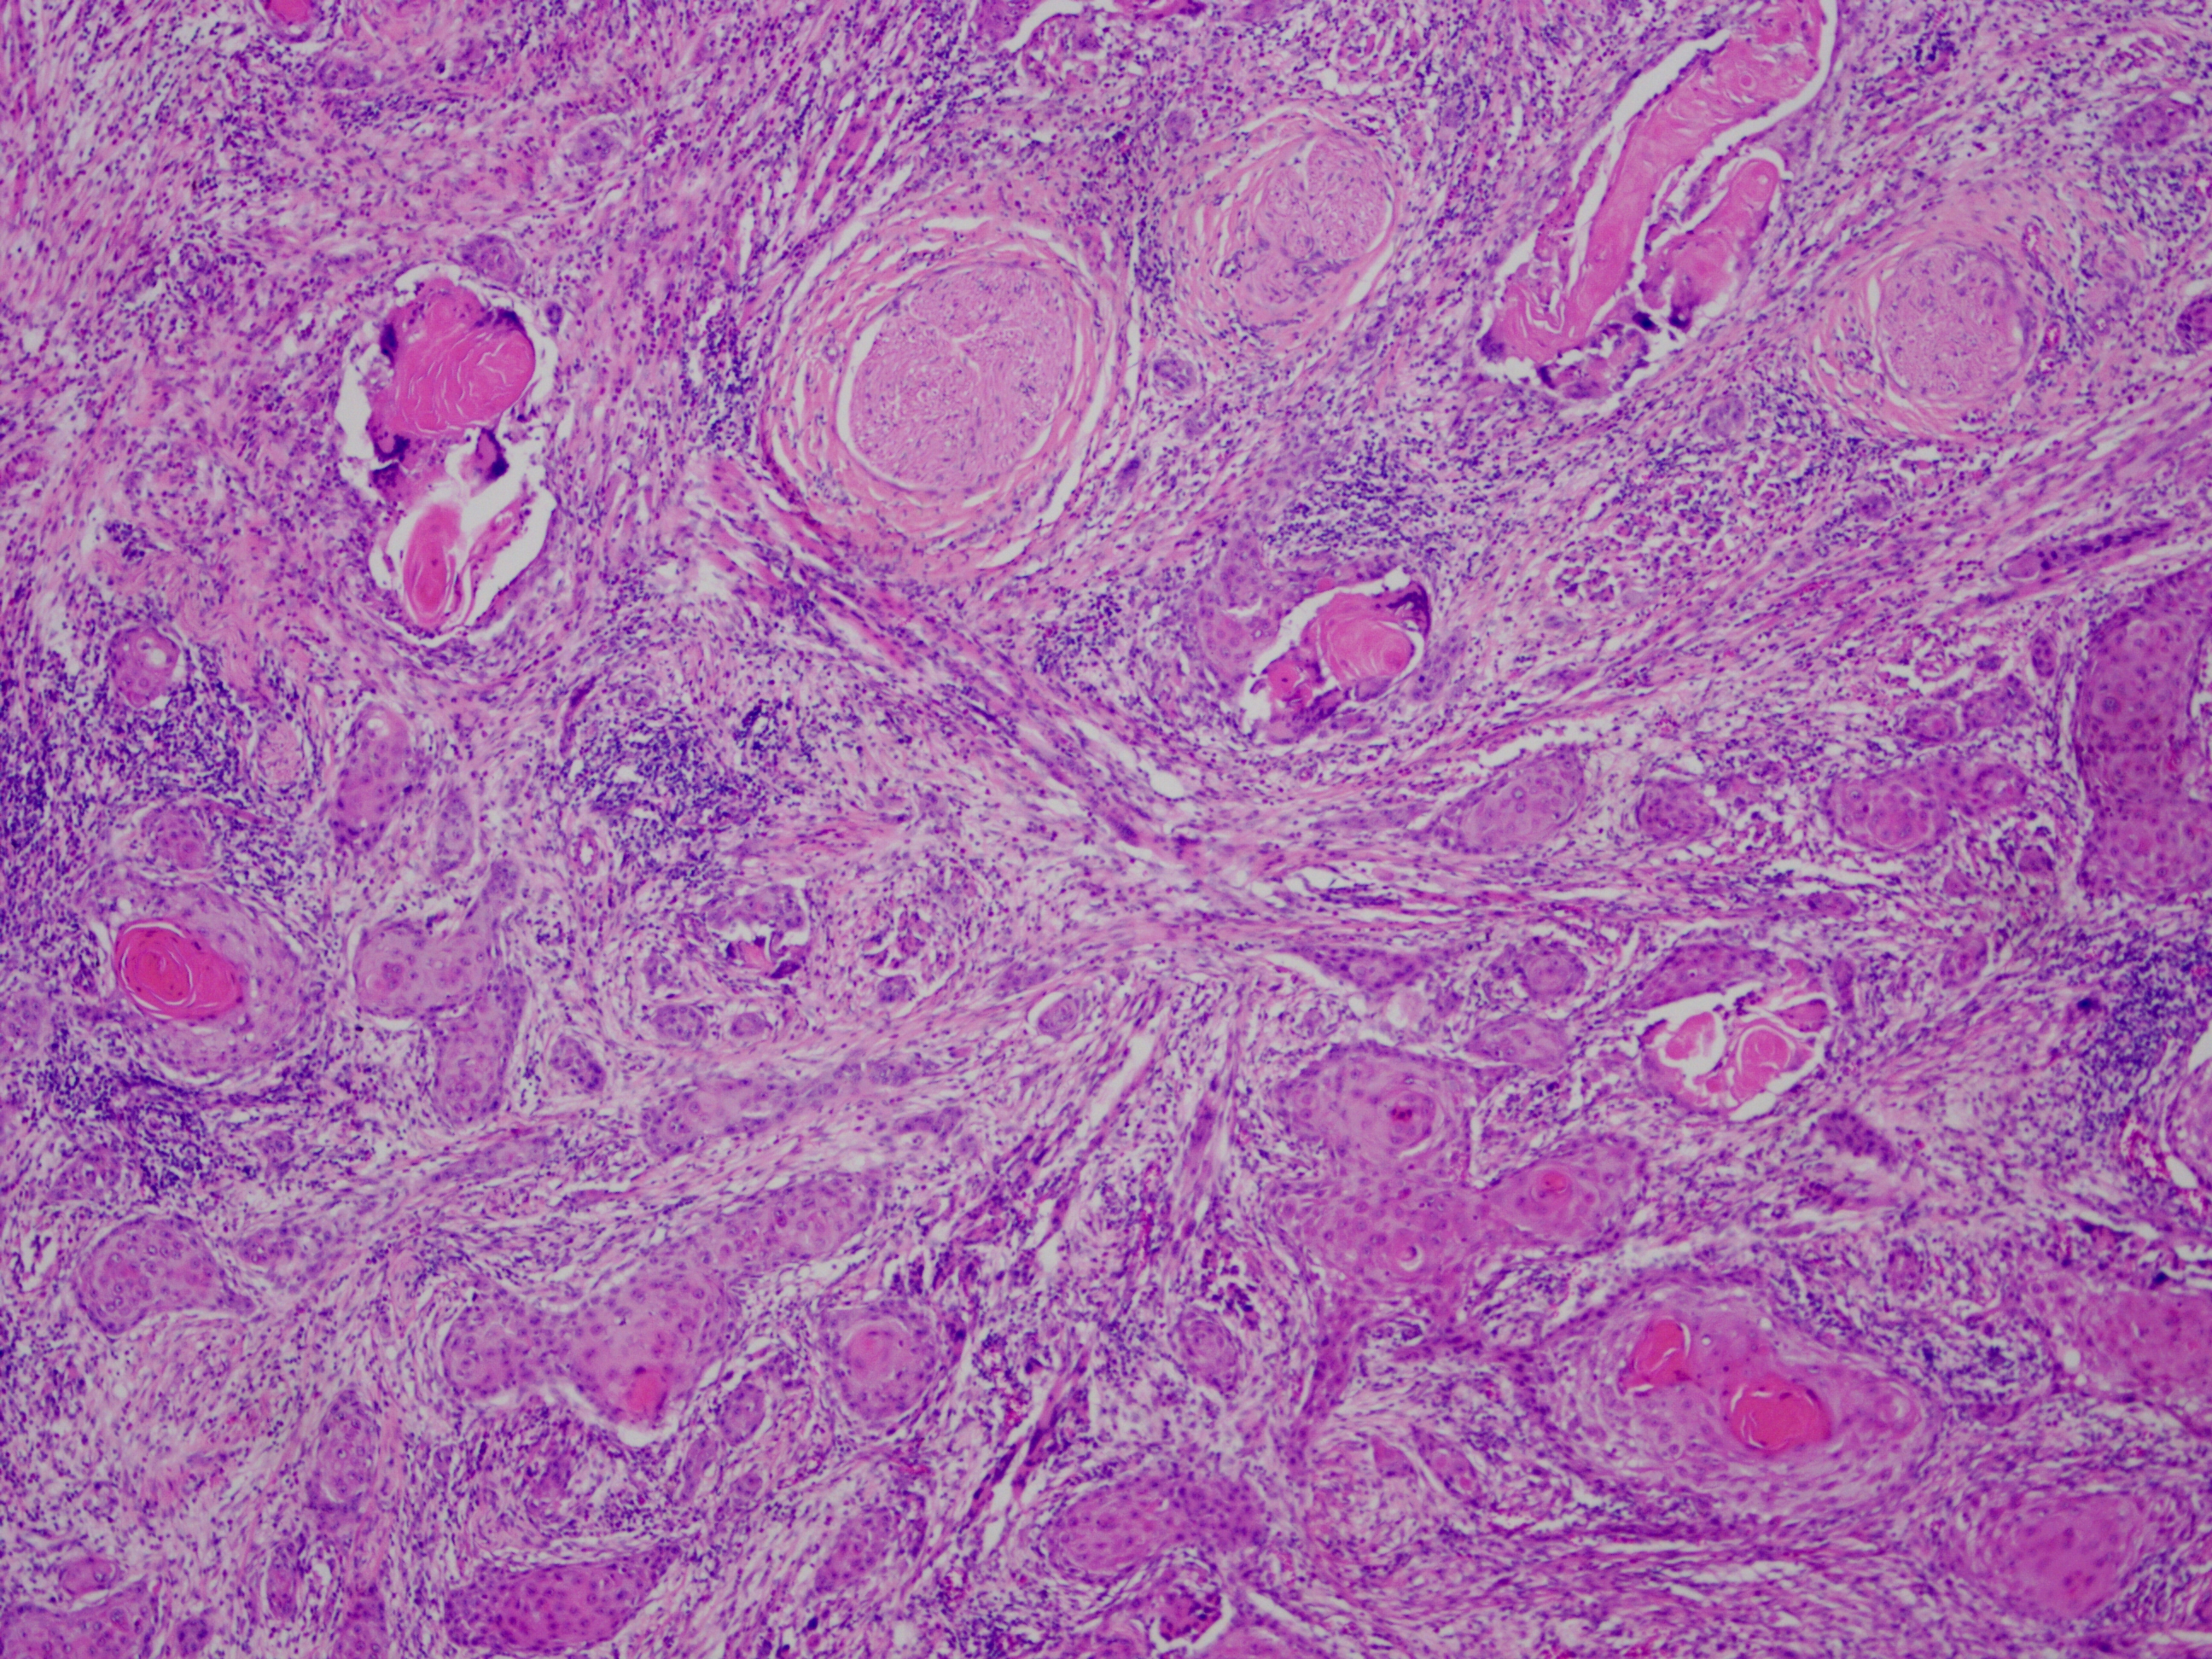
Figure 1. H&E, 4x objective.
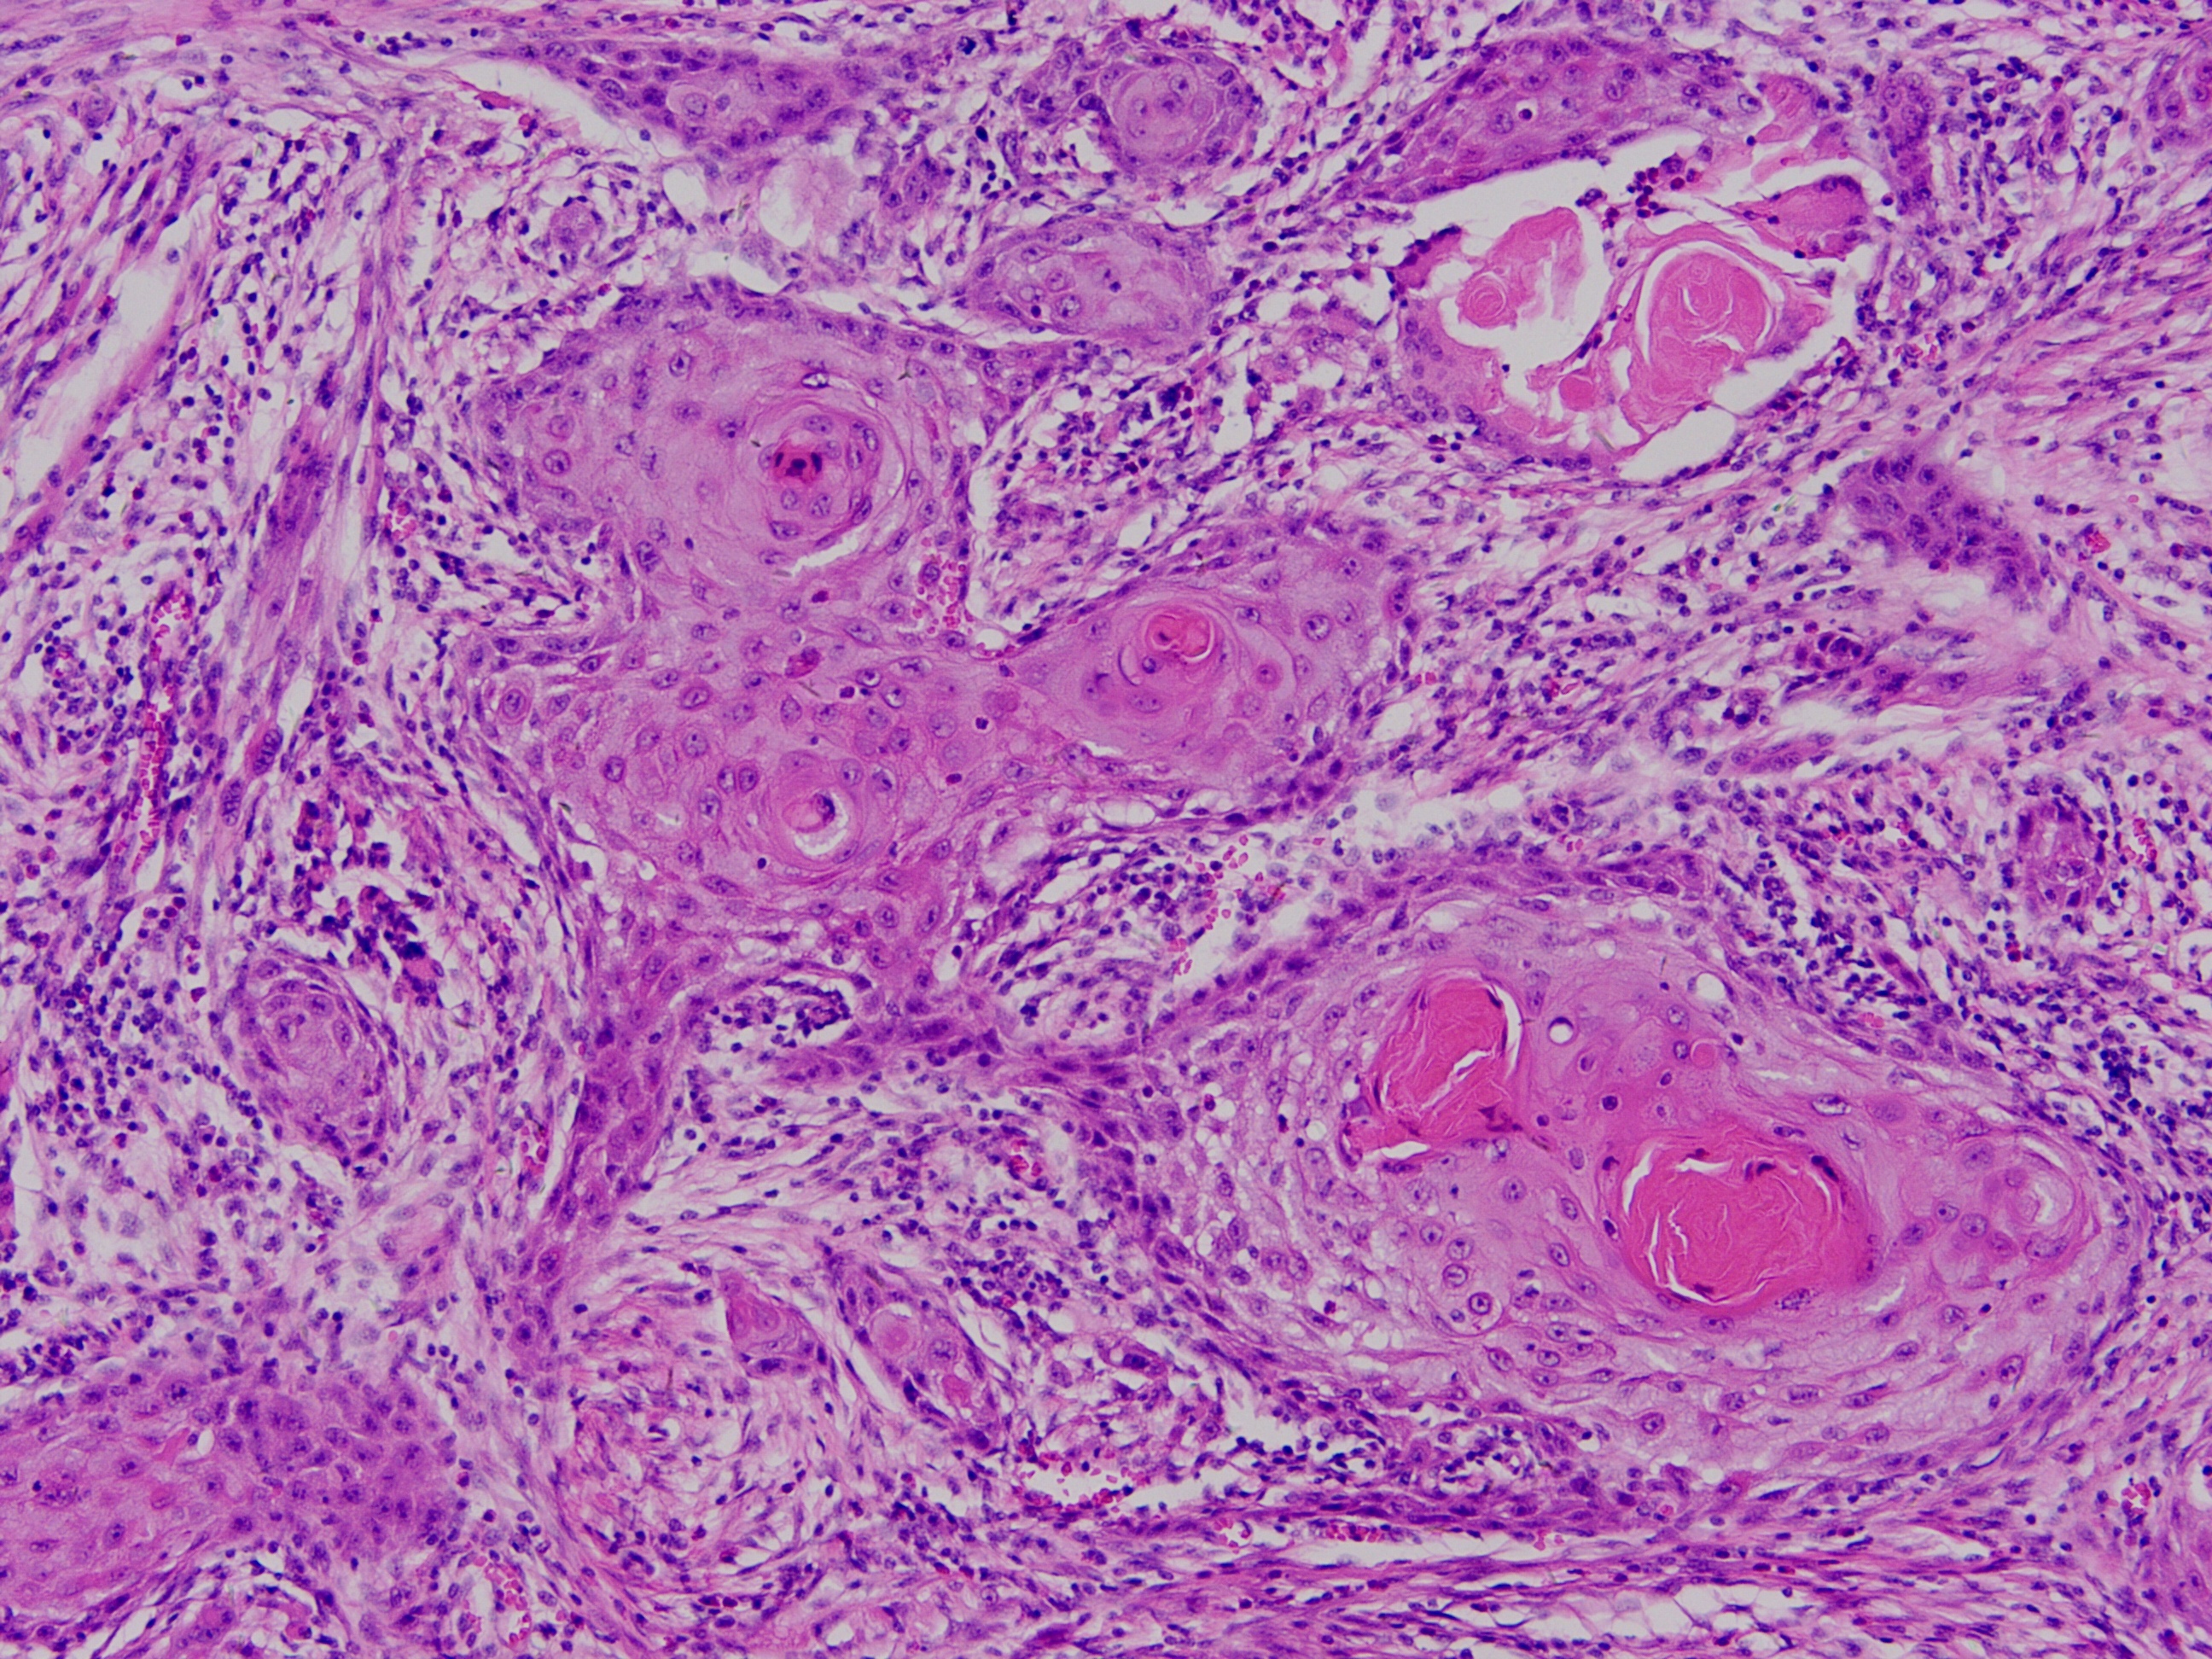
Figure 2. H&E, 10x objective.
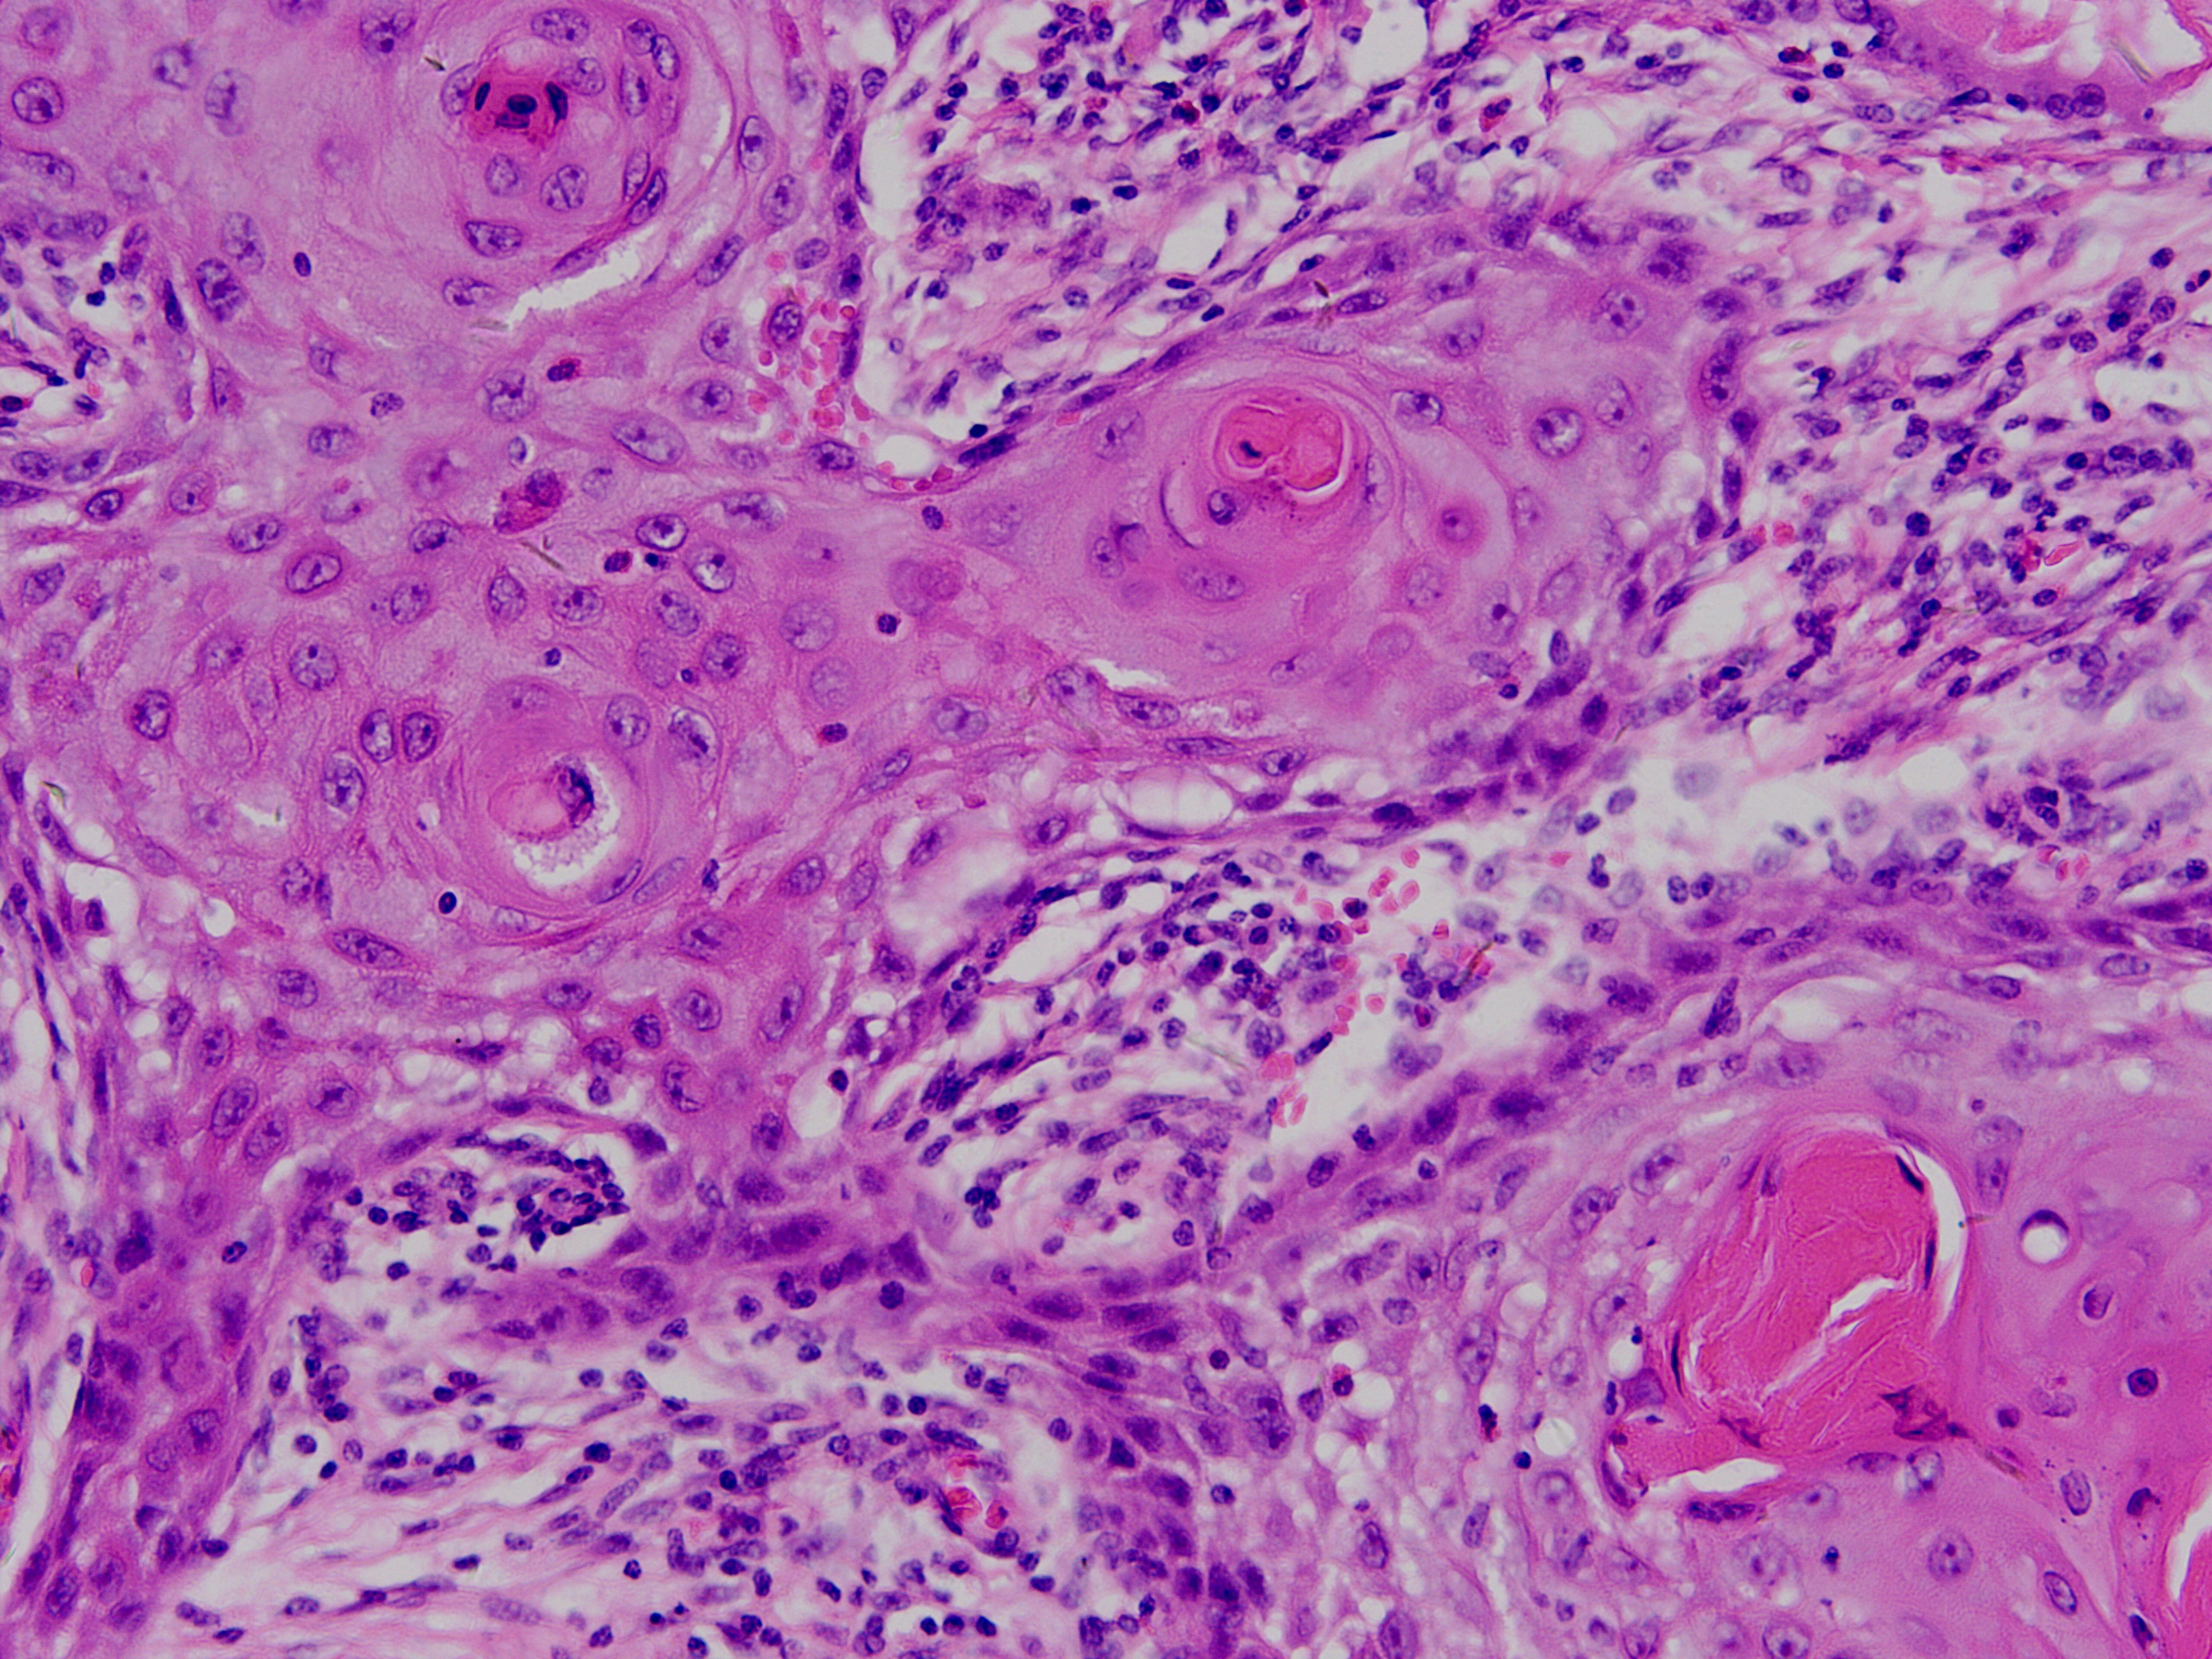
Figure 3. H&E, 20x objective.
Light microscopy, hematoxylin and eosin stain, tissue from the tongue. In view is the center of the lesion.
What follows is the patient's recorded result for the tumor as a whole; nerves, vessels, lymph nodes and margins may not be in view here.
{
  "diagnosis": "oral squamous cell carcinoma",
  "differentiation": "moderately differentiated",
  "recorded_in_chart": {
    "perineural_invasion": false,
    "vascular_invasion": false,
    "lymph_node_metastasis": false,
    "surgical_margin": "negative"
  }
}